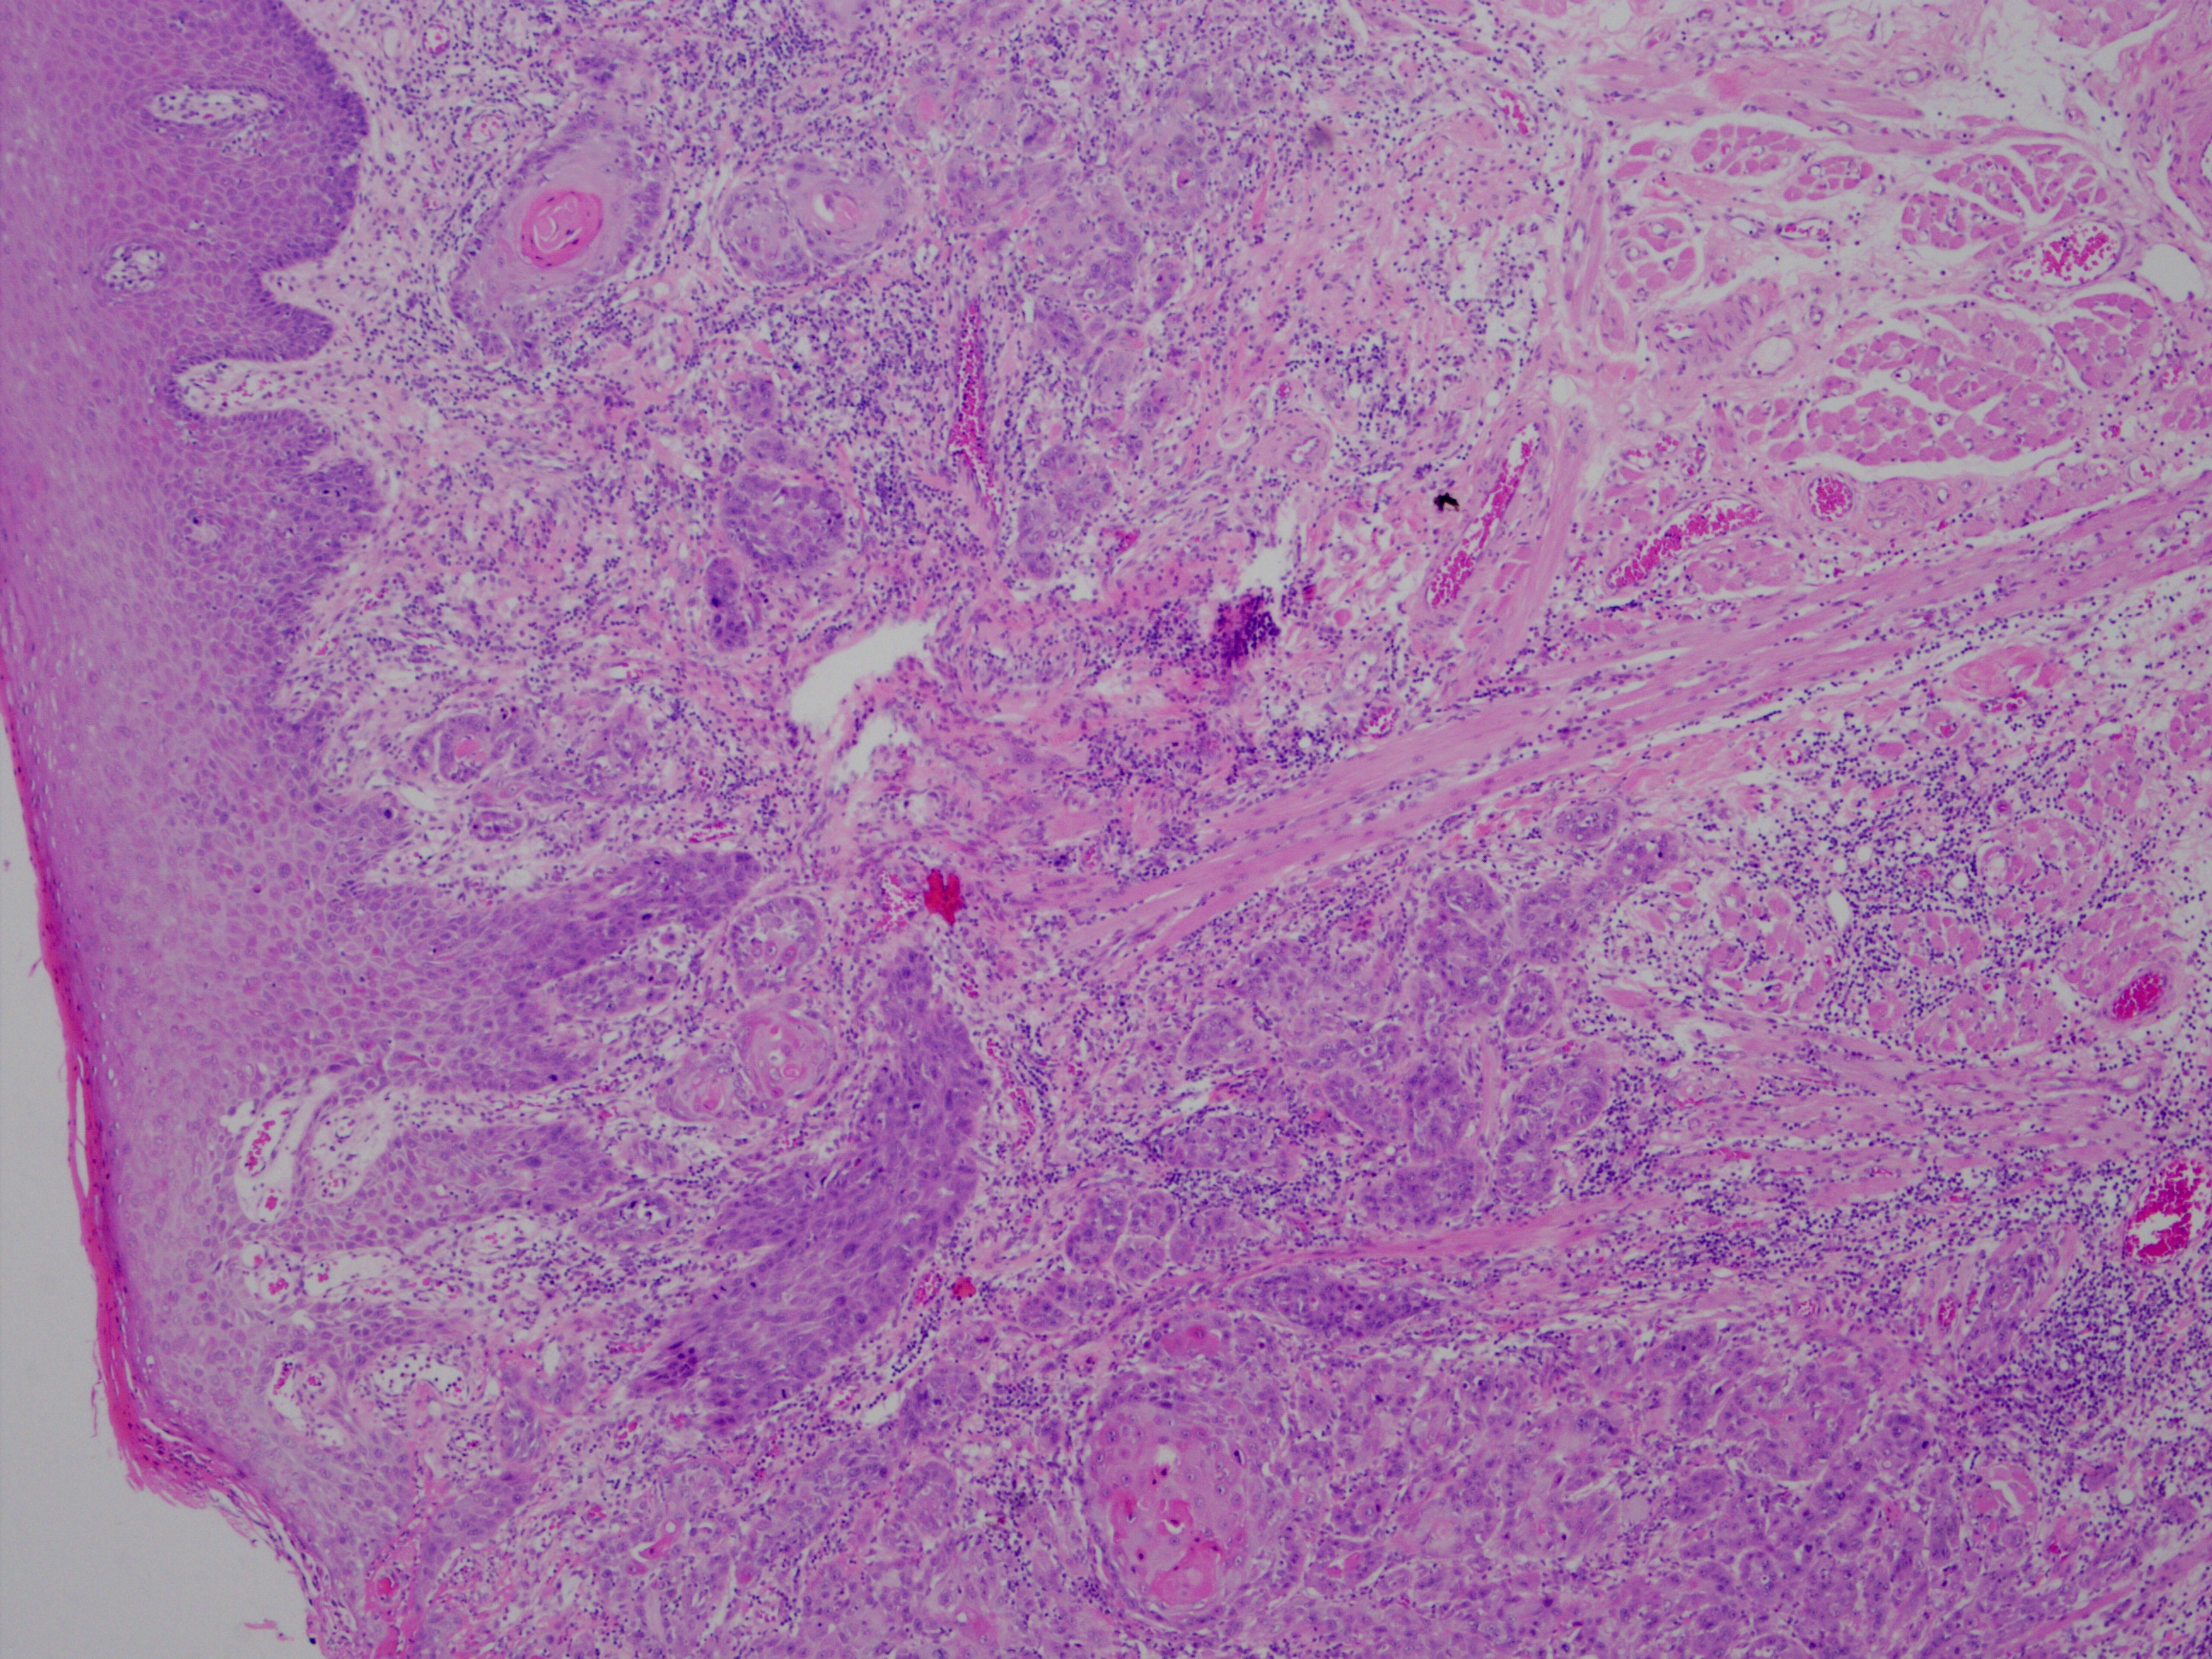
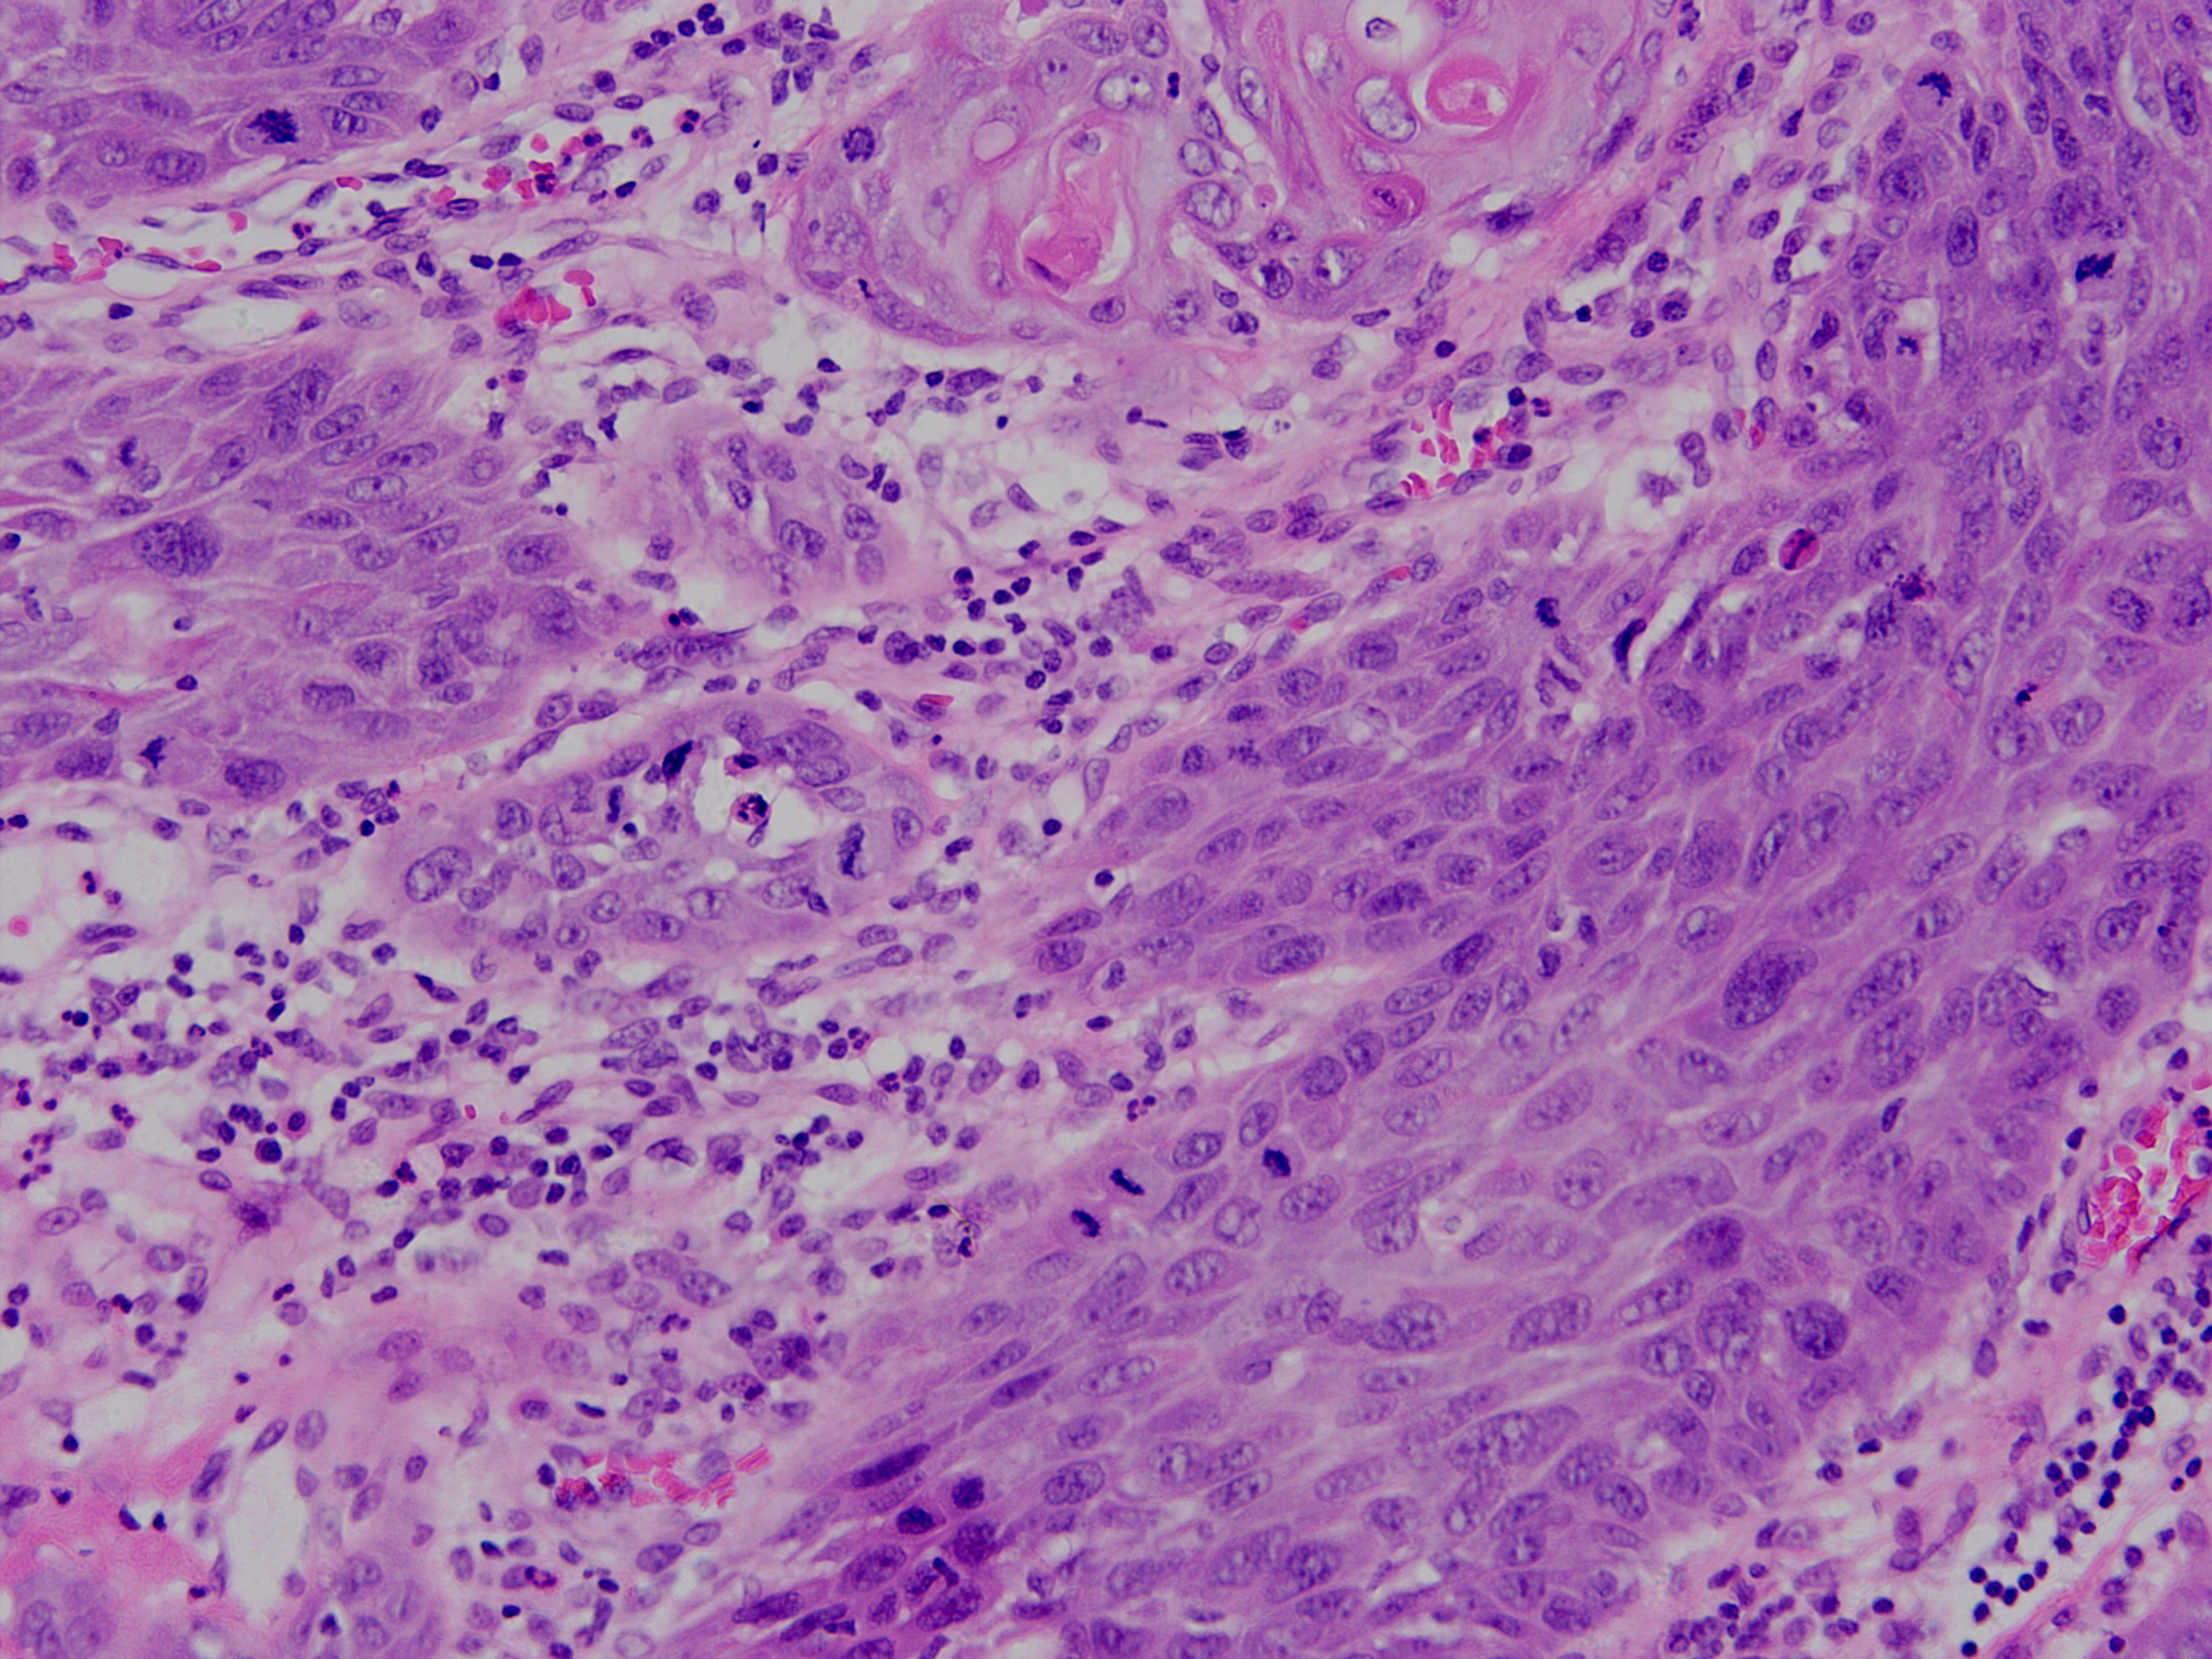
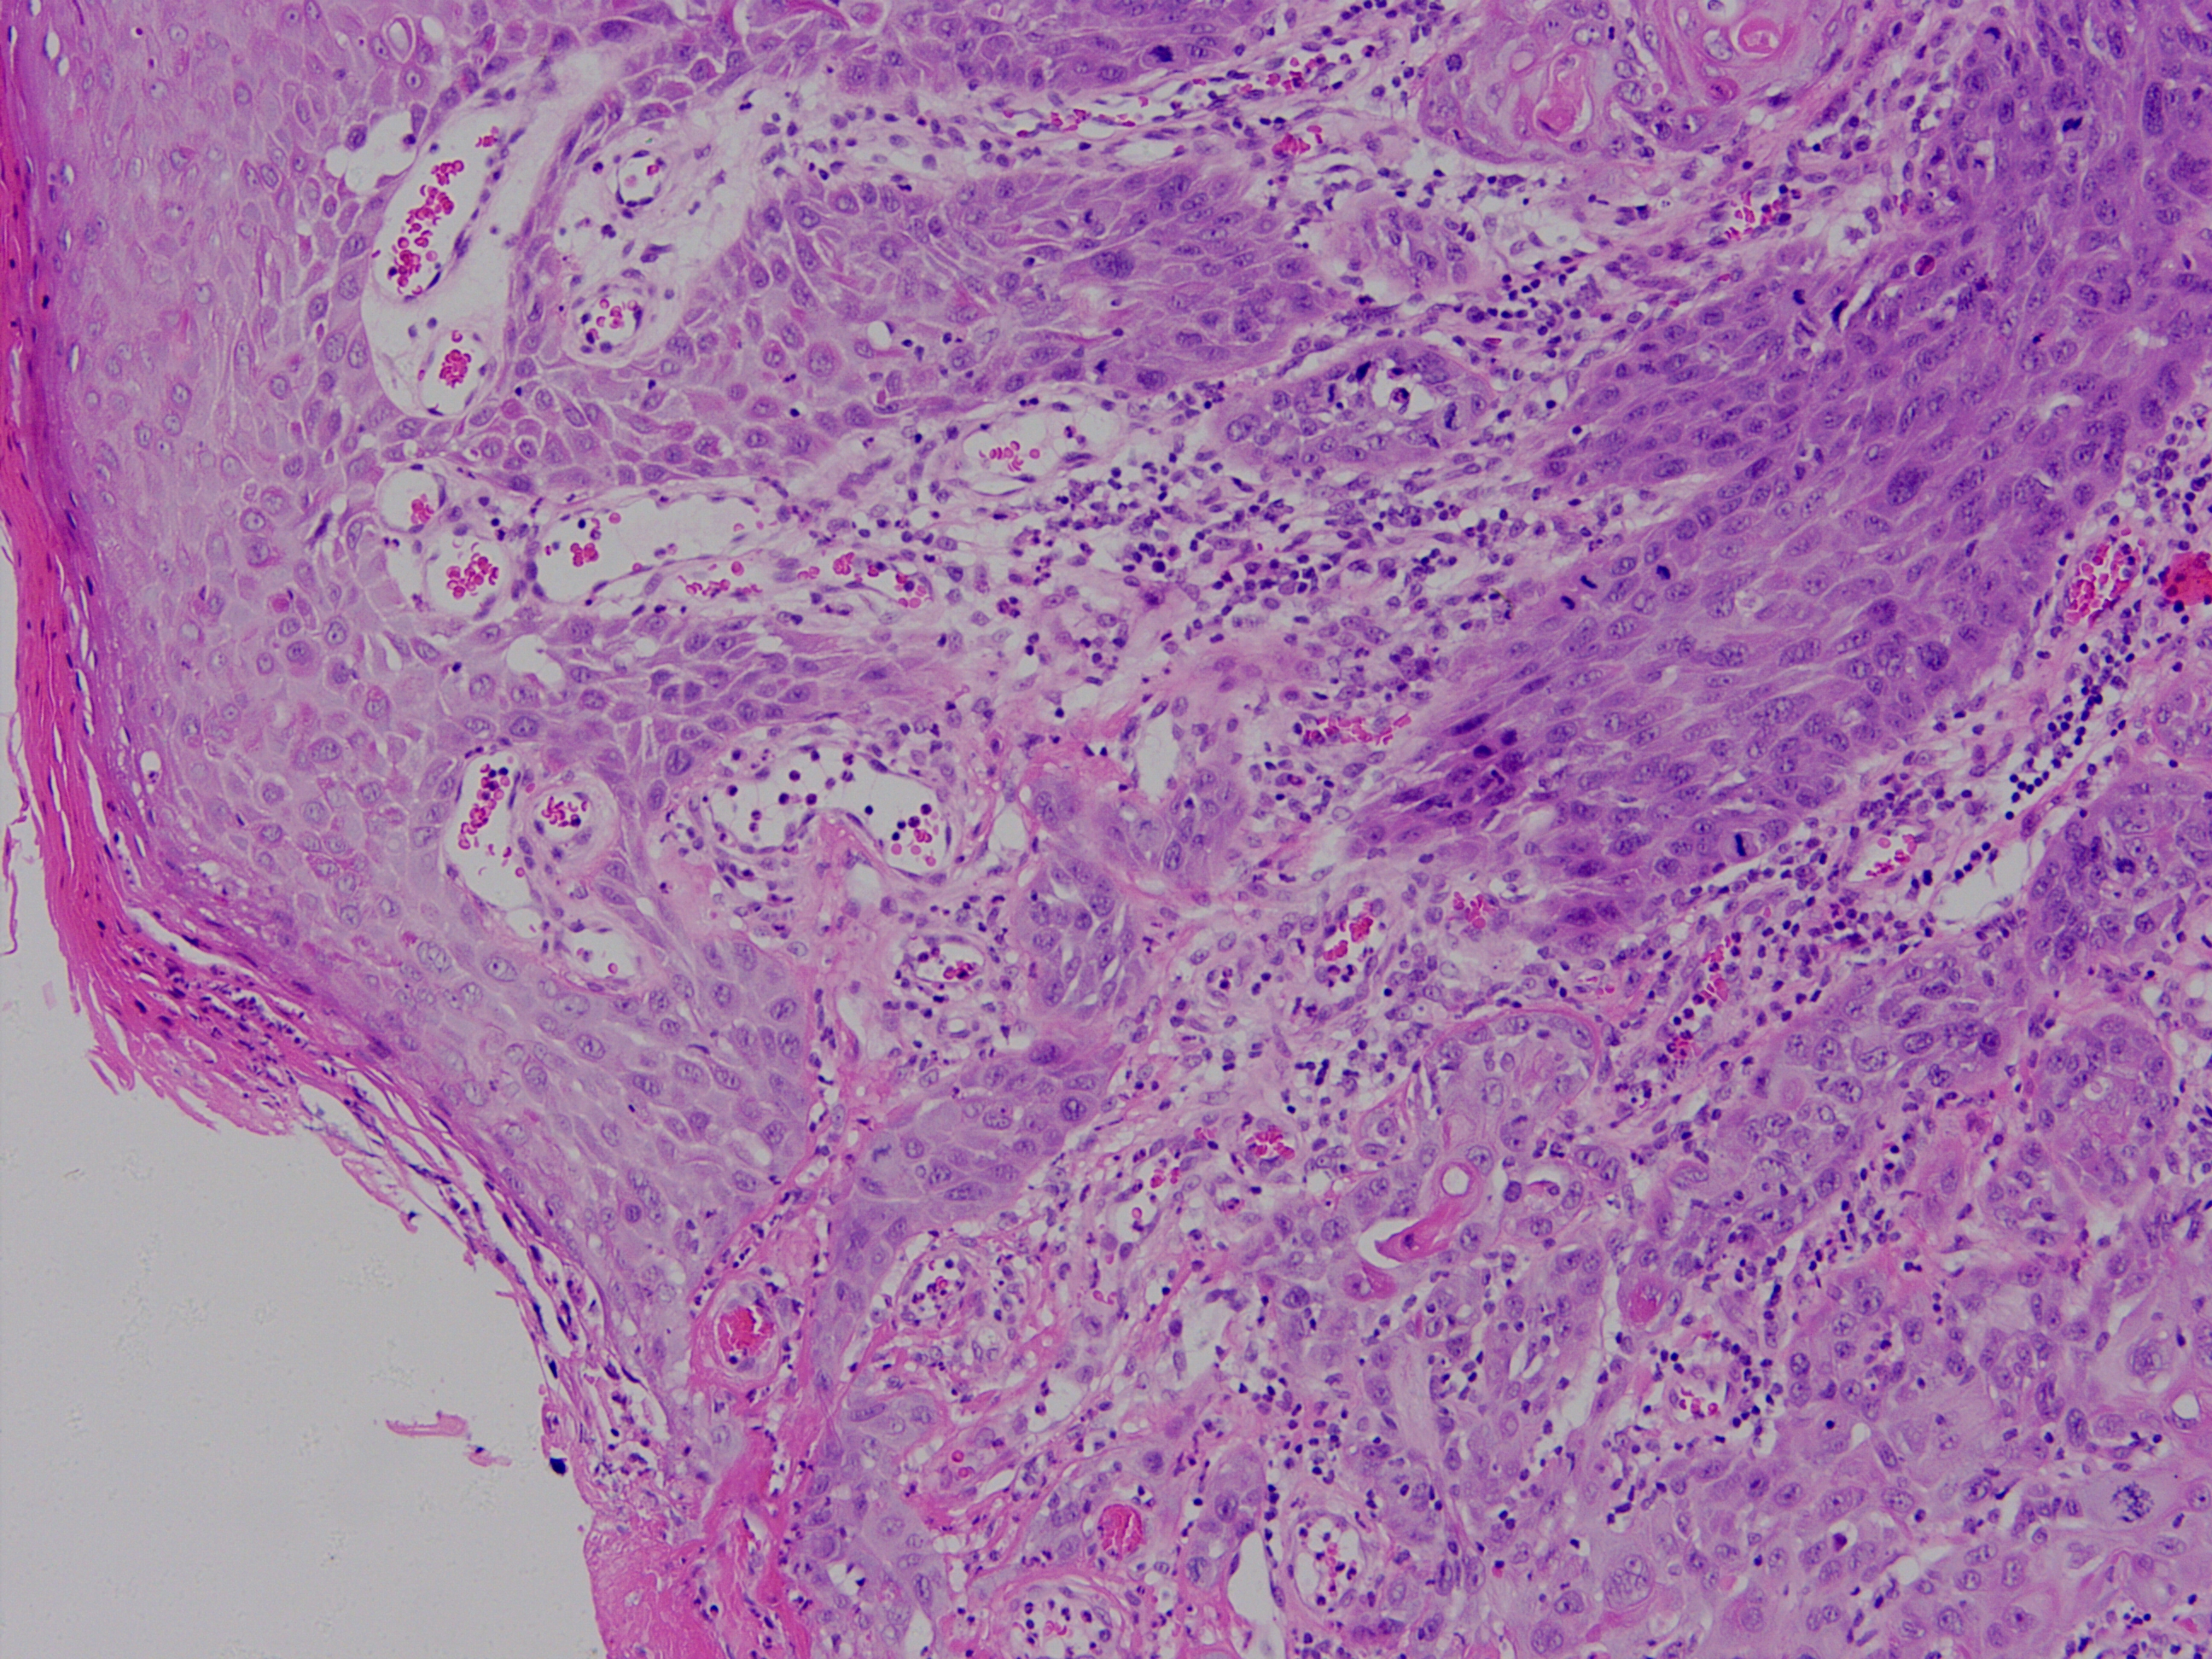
H&E-stained tissue from a patient who had surgery for a lesion of the tongue. The photos show the lesion at total magnifications of 40×, 200× and 100×, in that order.
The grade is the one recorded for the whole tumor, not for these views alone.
Diagnosis: oral squamous cell carcinoma
Differentiation: moderately differentiated